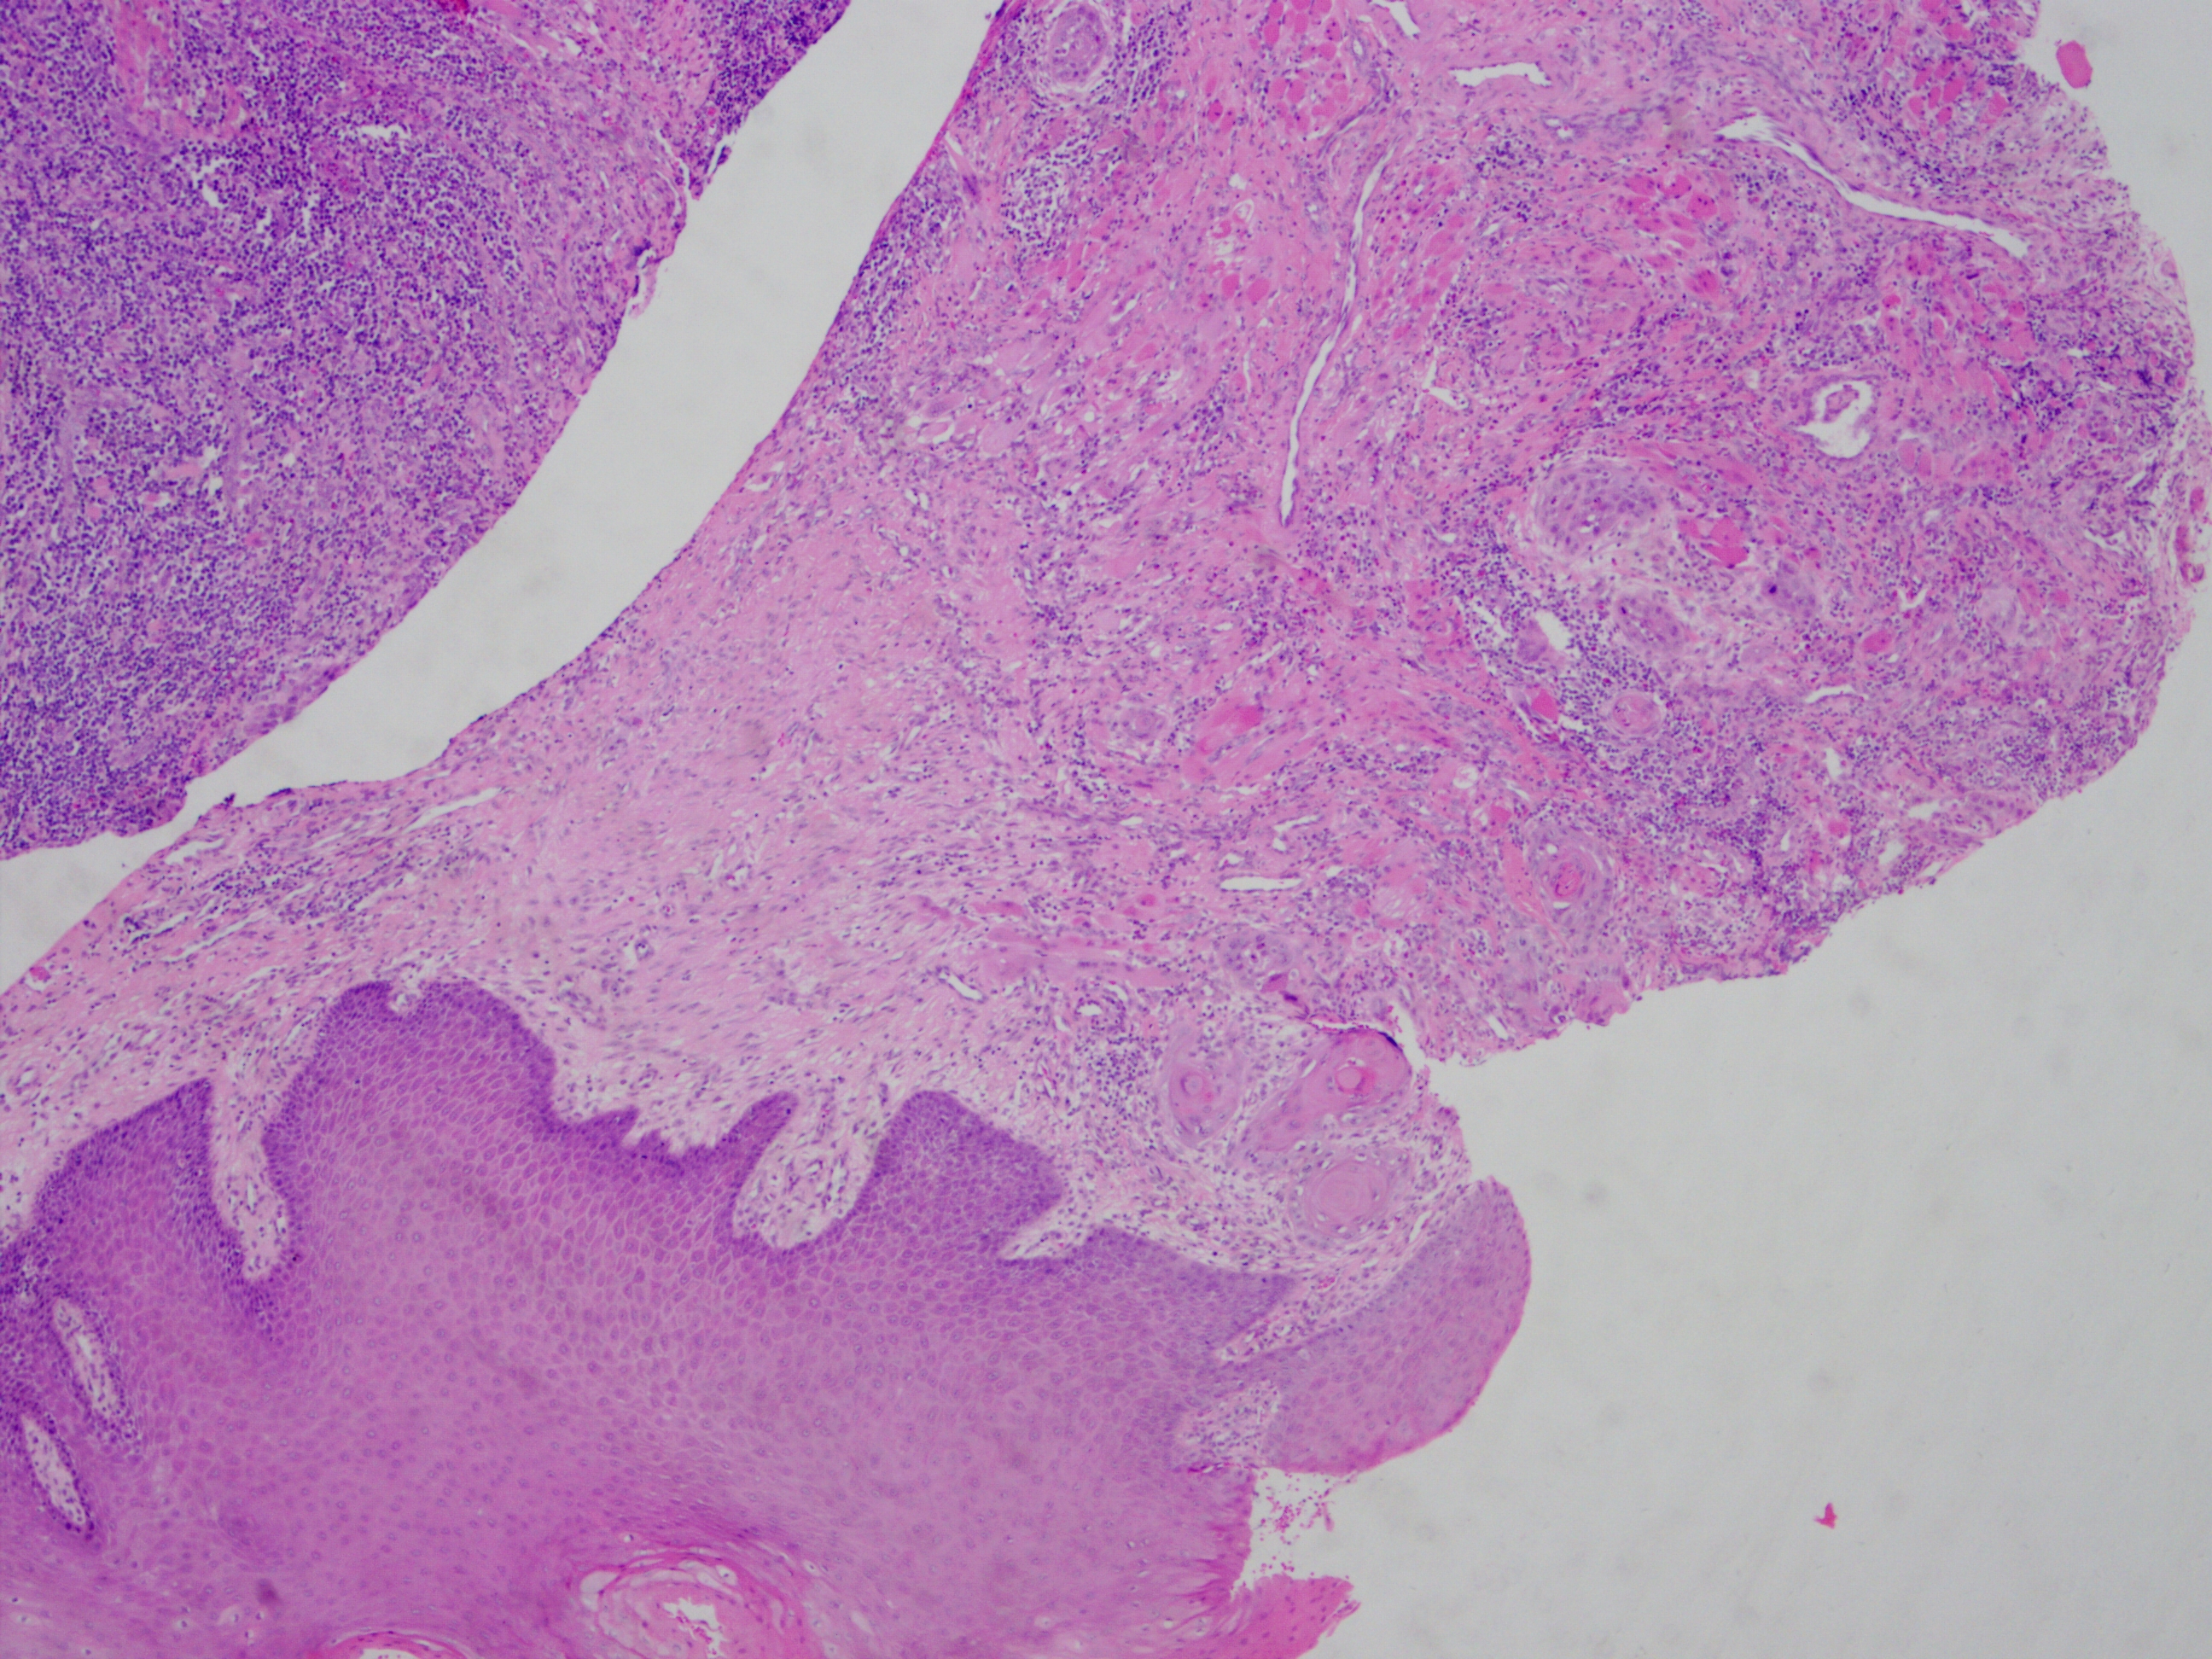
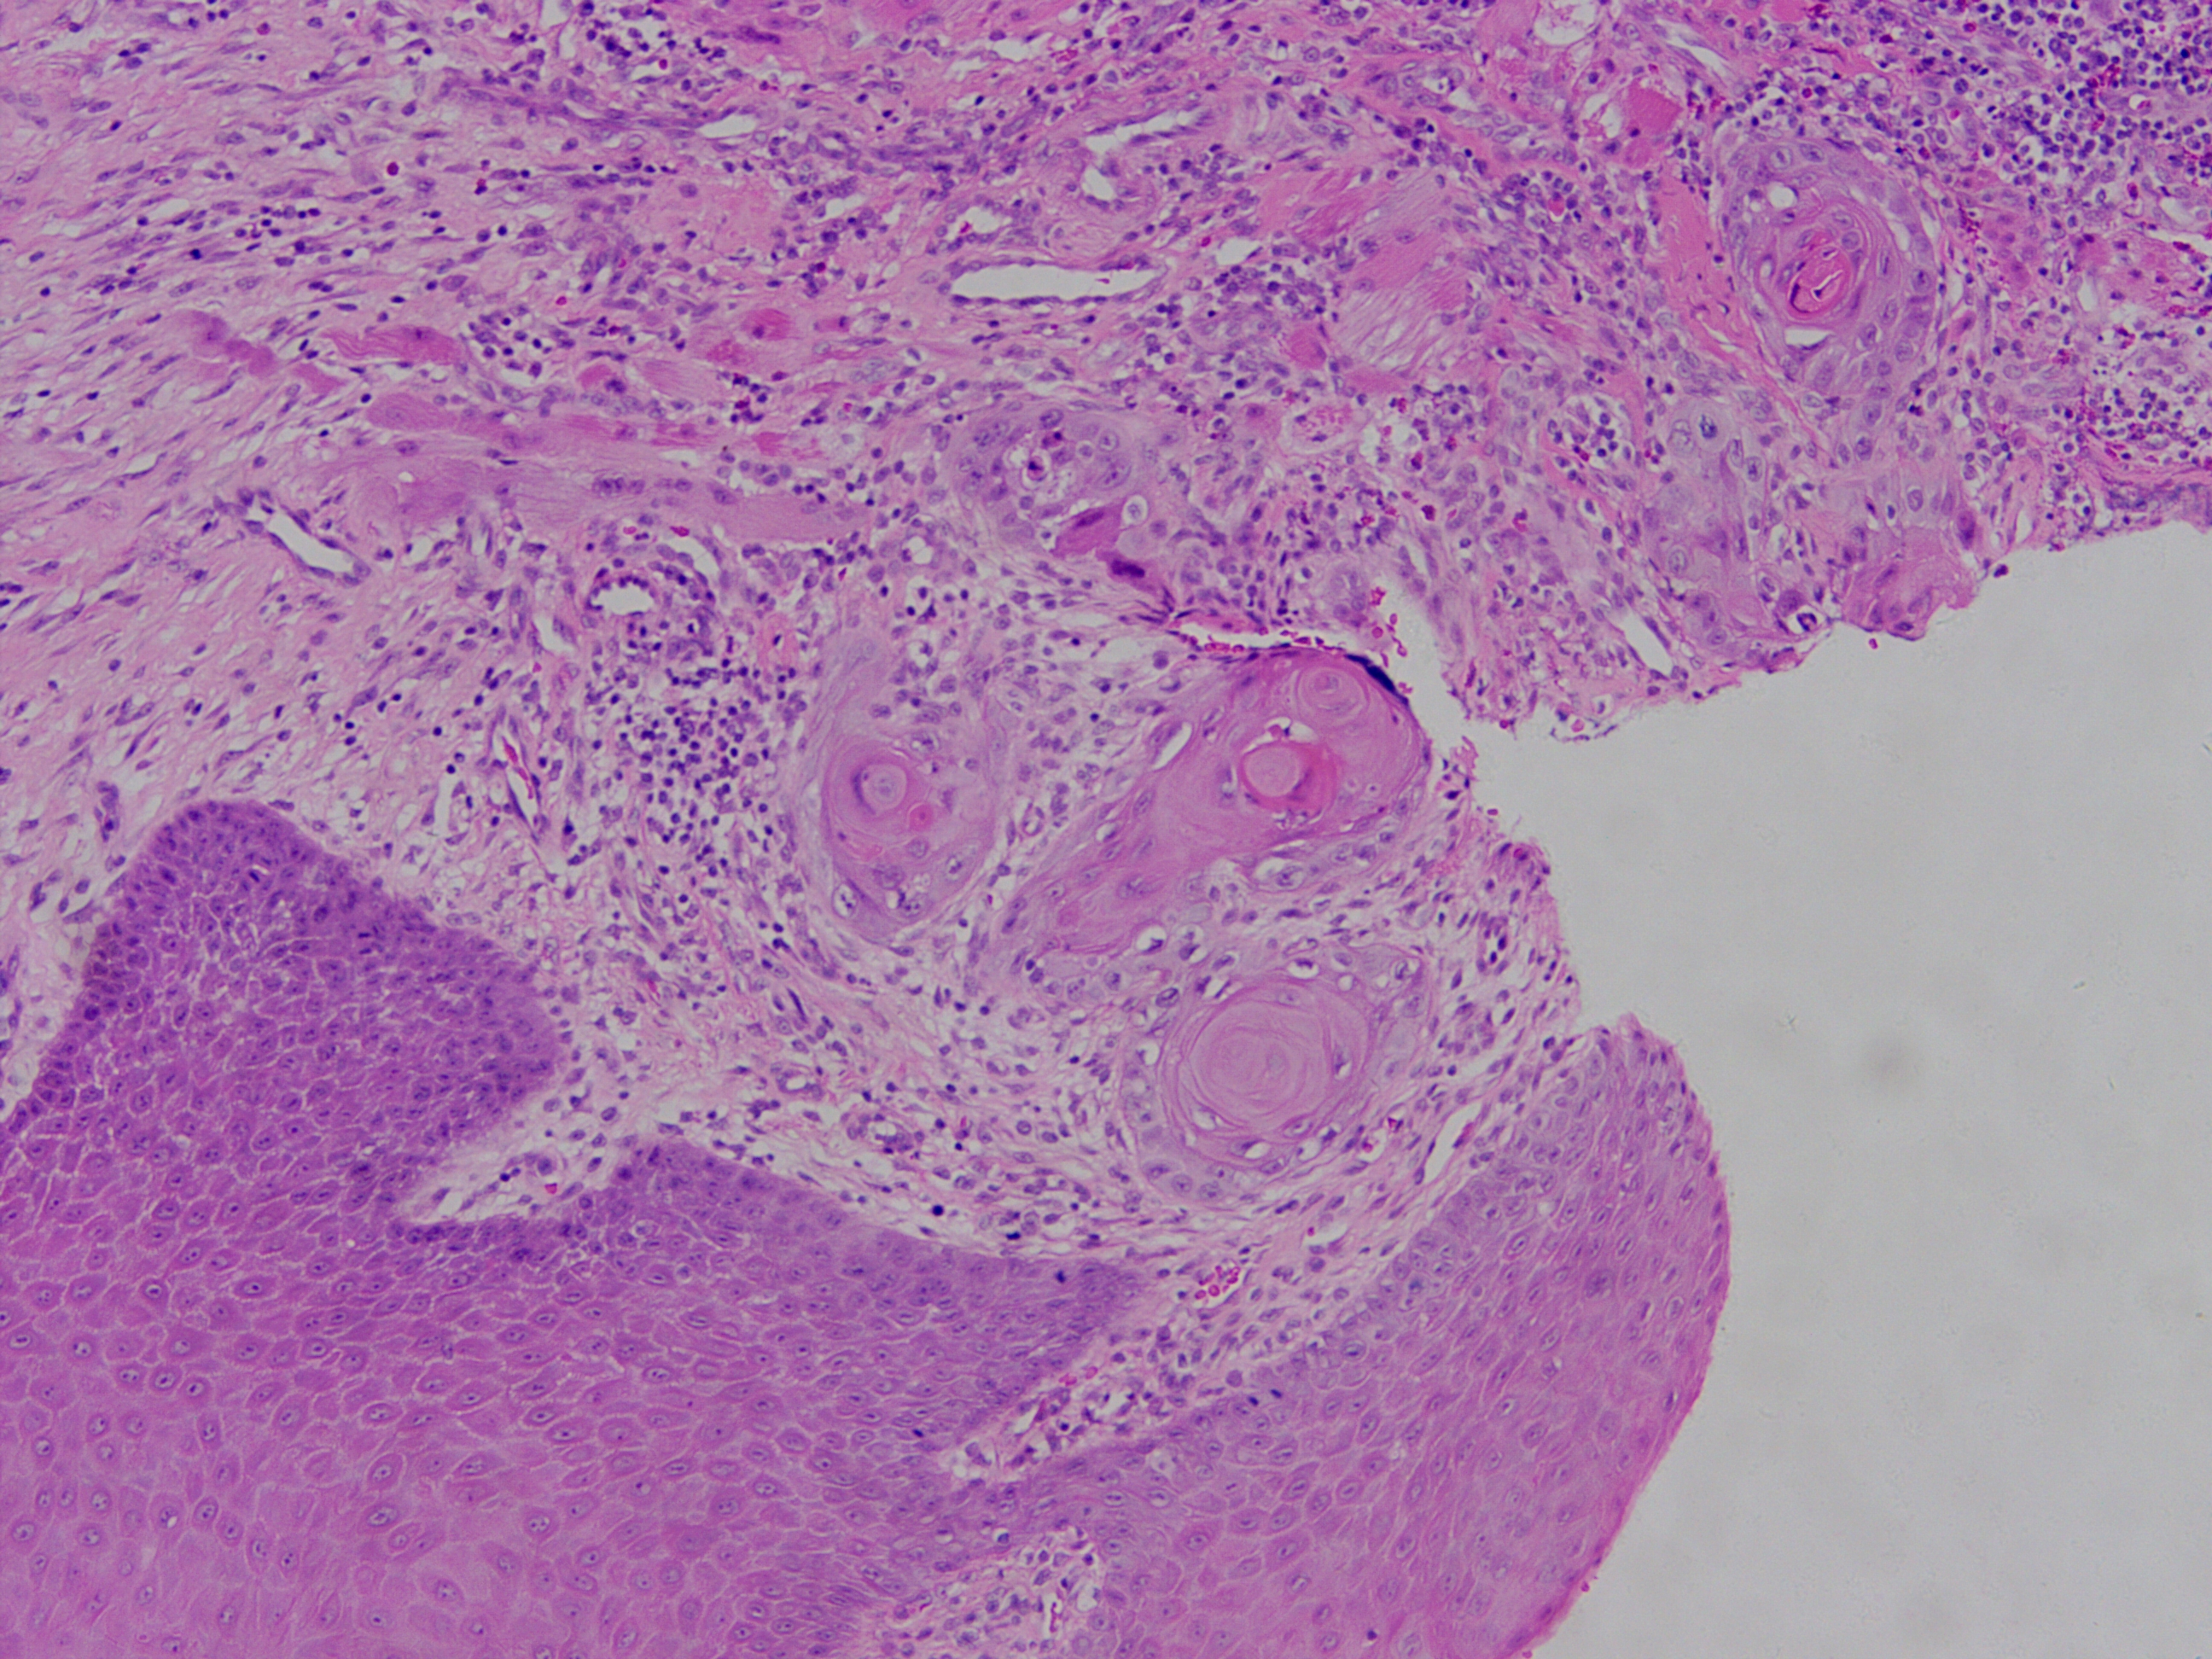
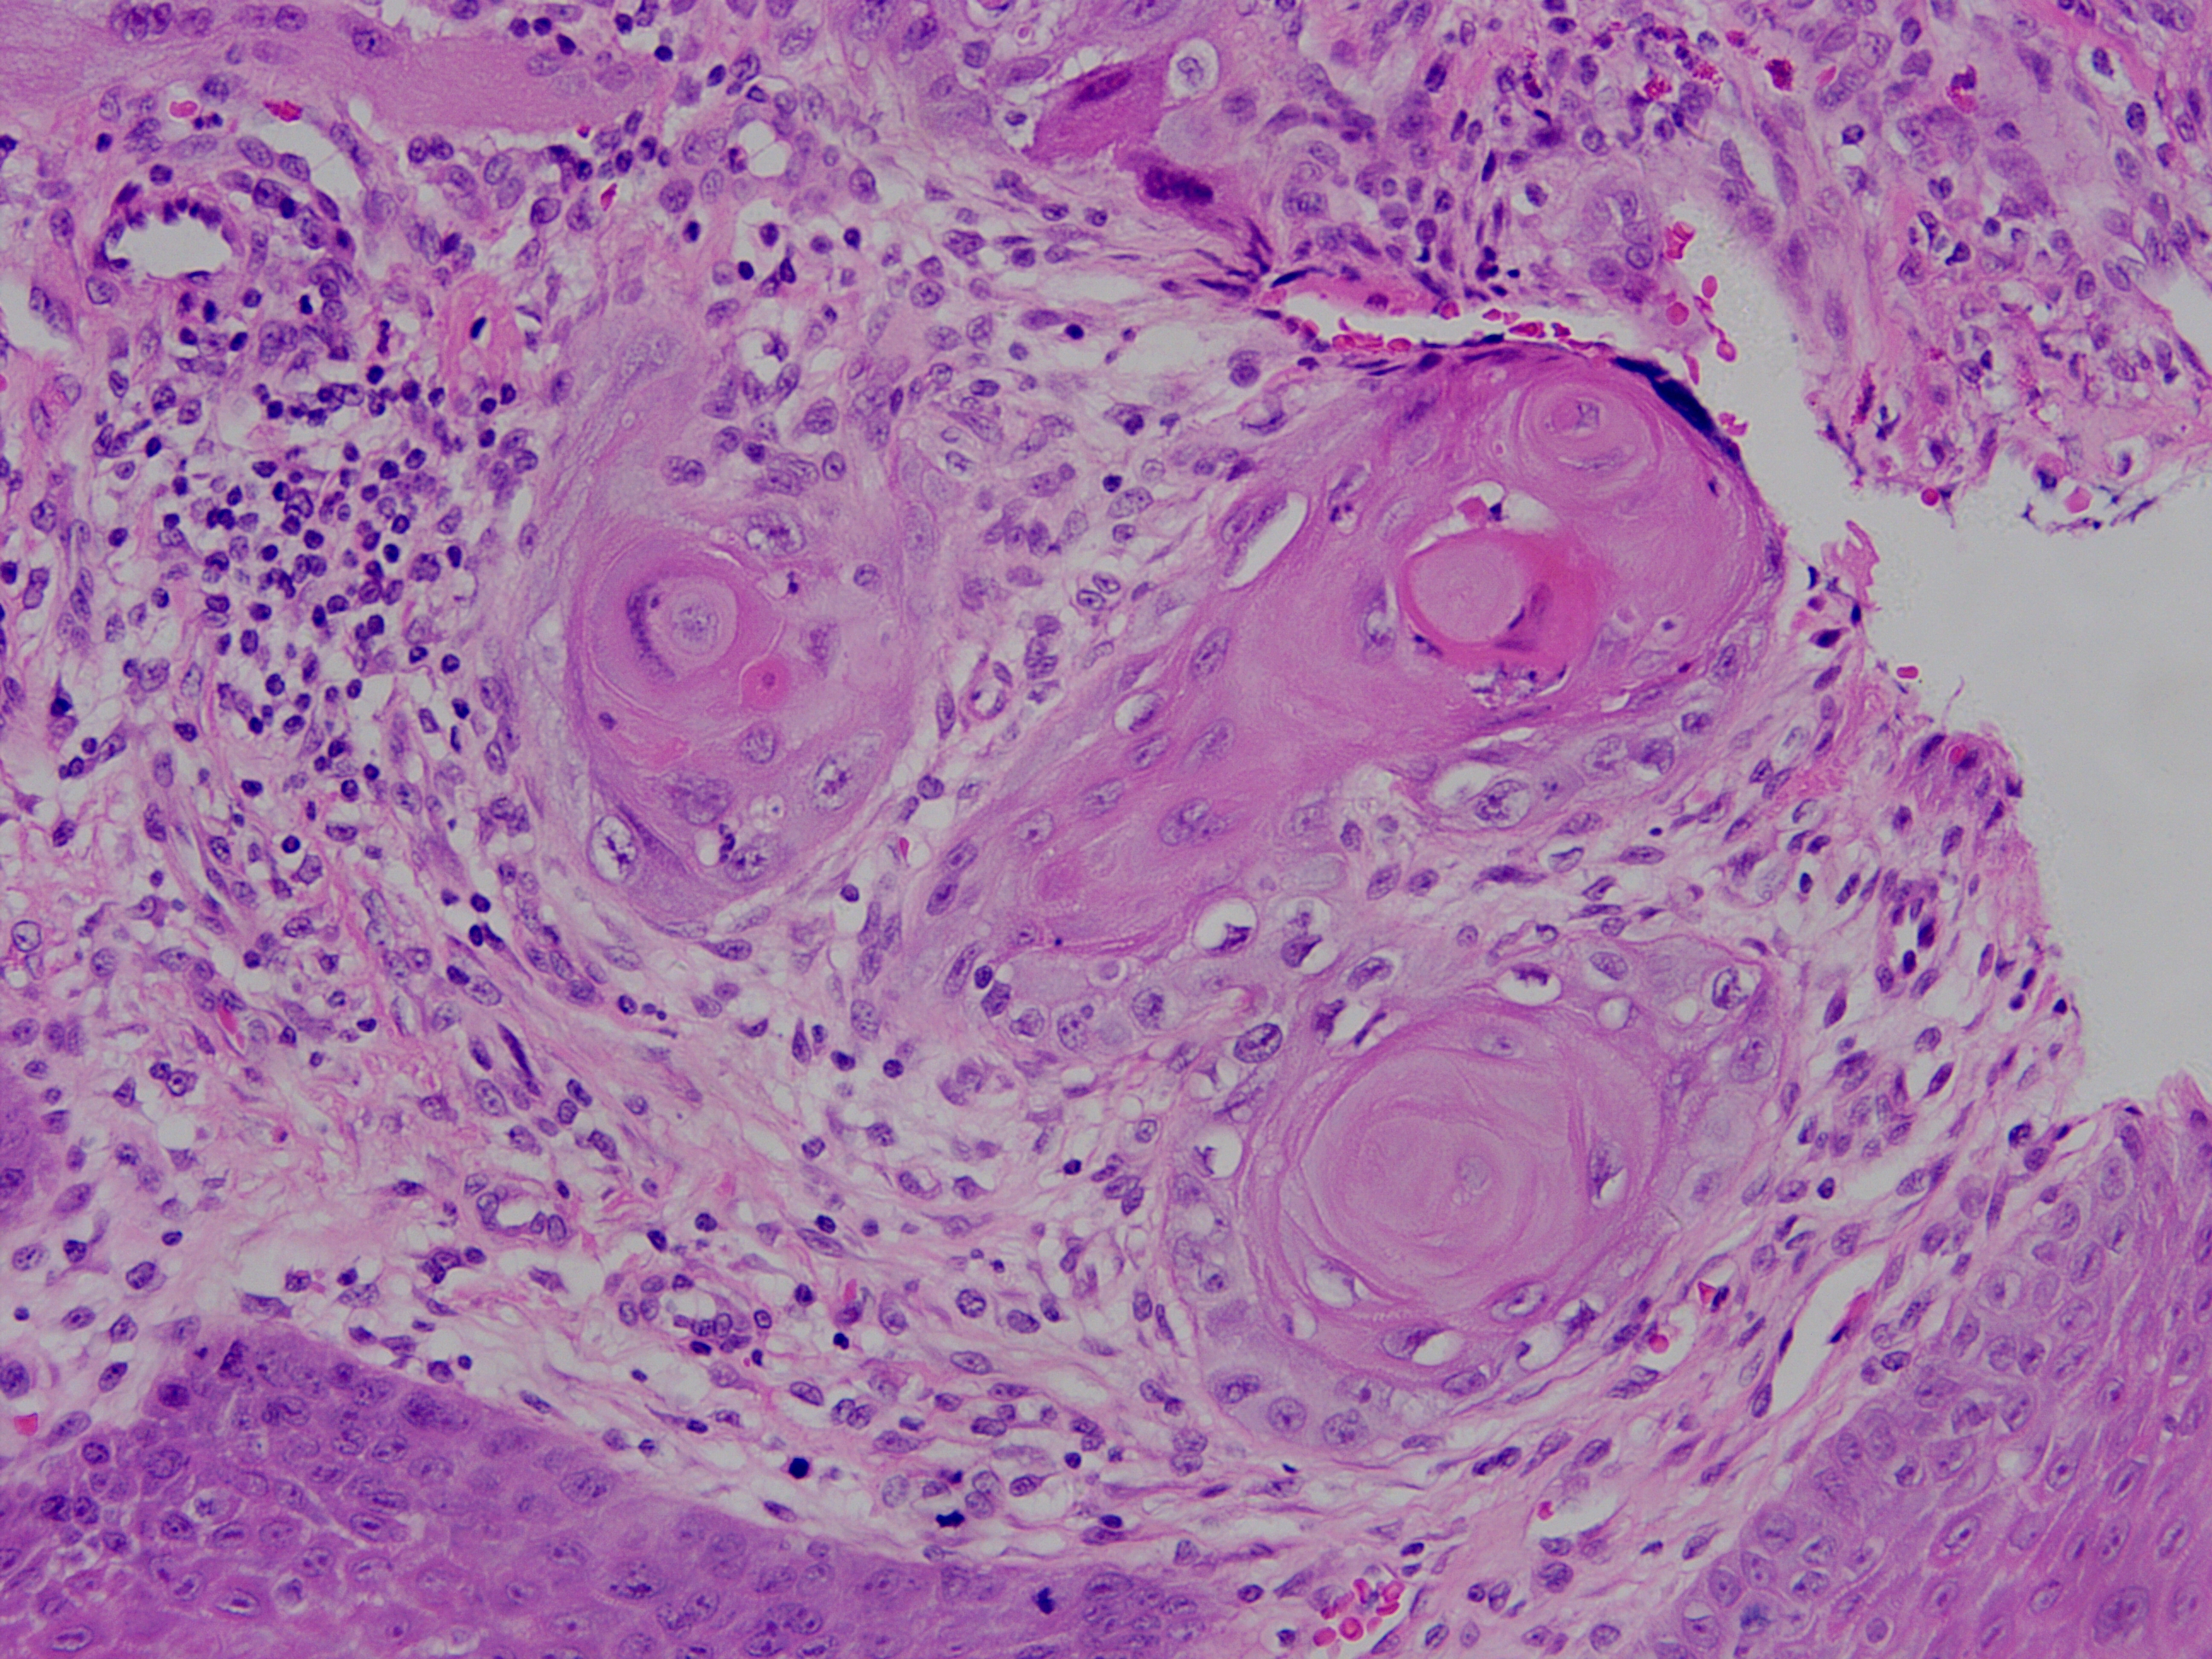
Three microscope photos at ×40, ×100 and ×200, in that order: a lesion removed from the tongue, stained with H&E, showing the lesion.
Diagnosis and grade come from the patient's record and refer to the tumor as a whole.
The diagnosis is well differentiated oral squamous cell carcinoma.